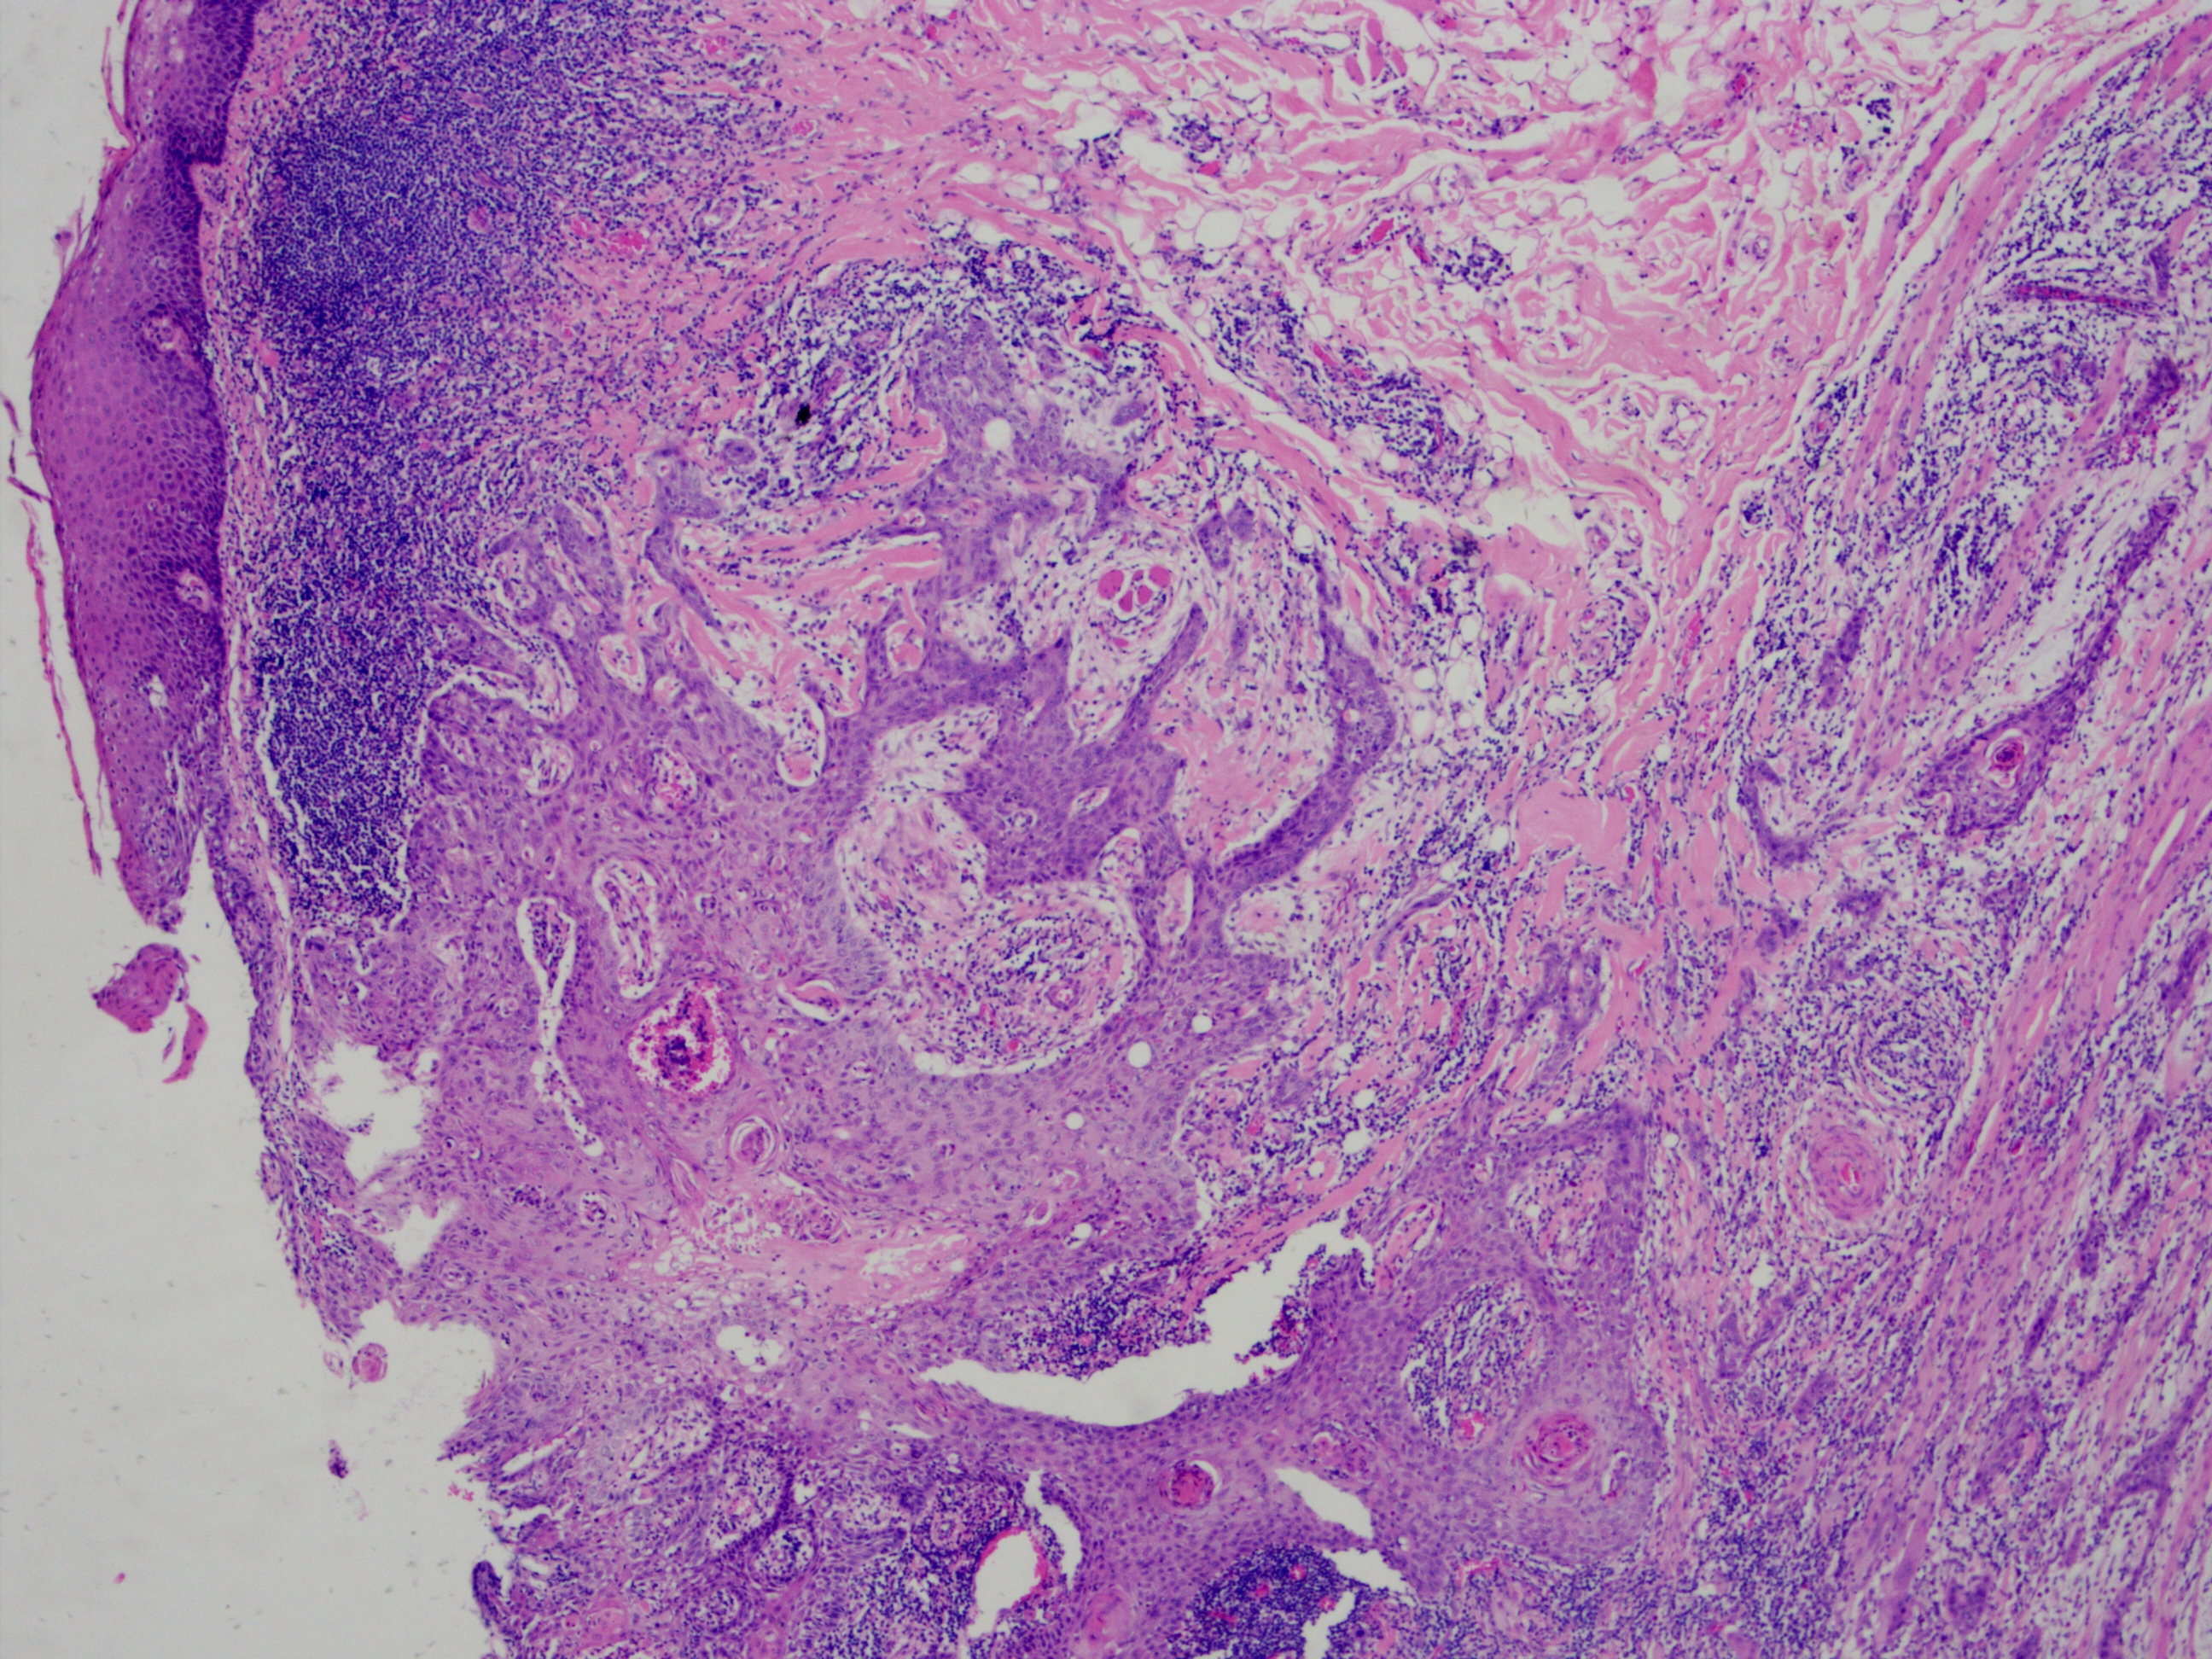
View 1: ×40.
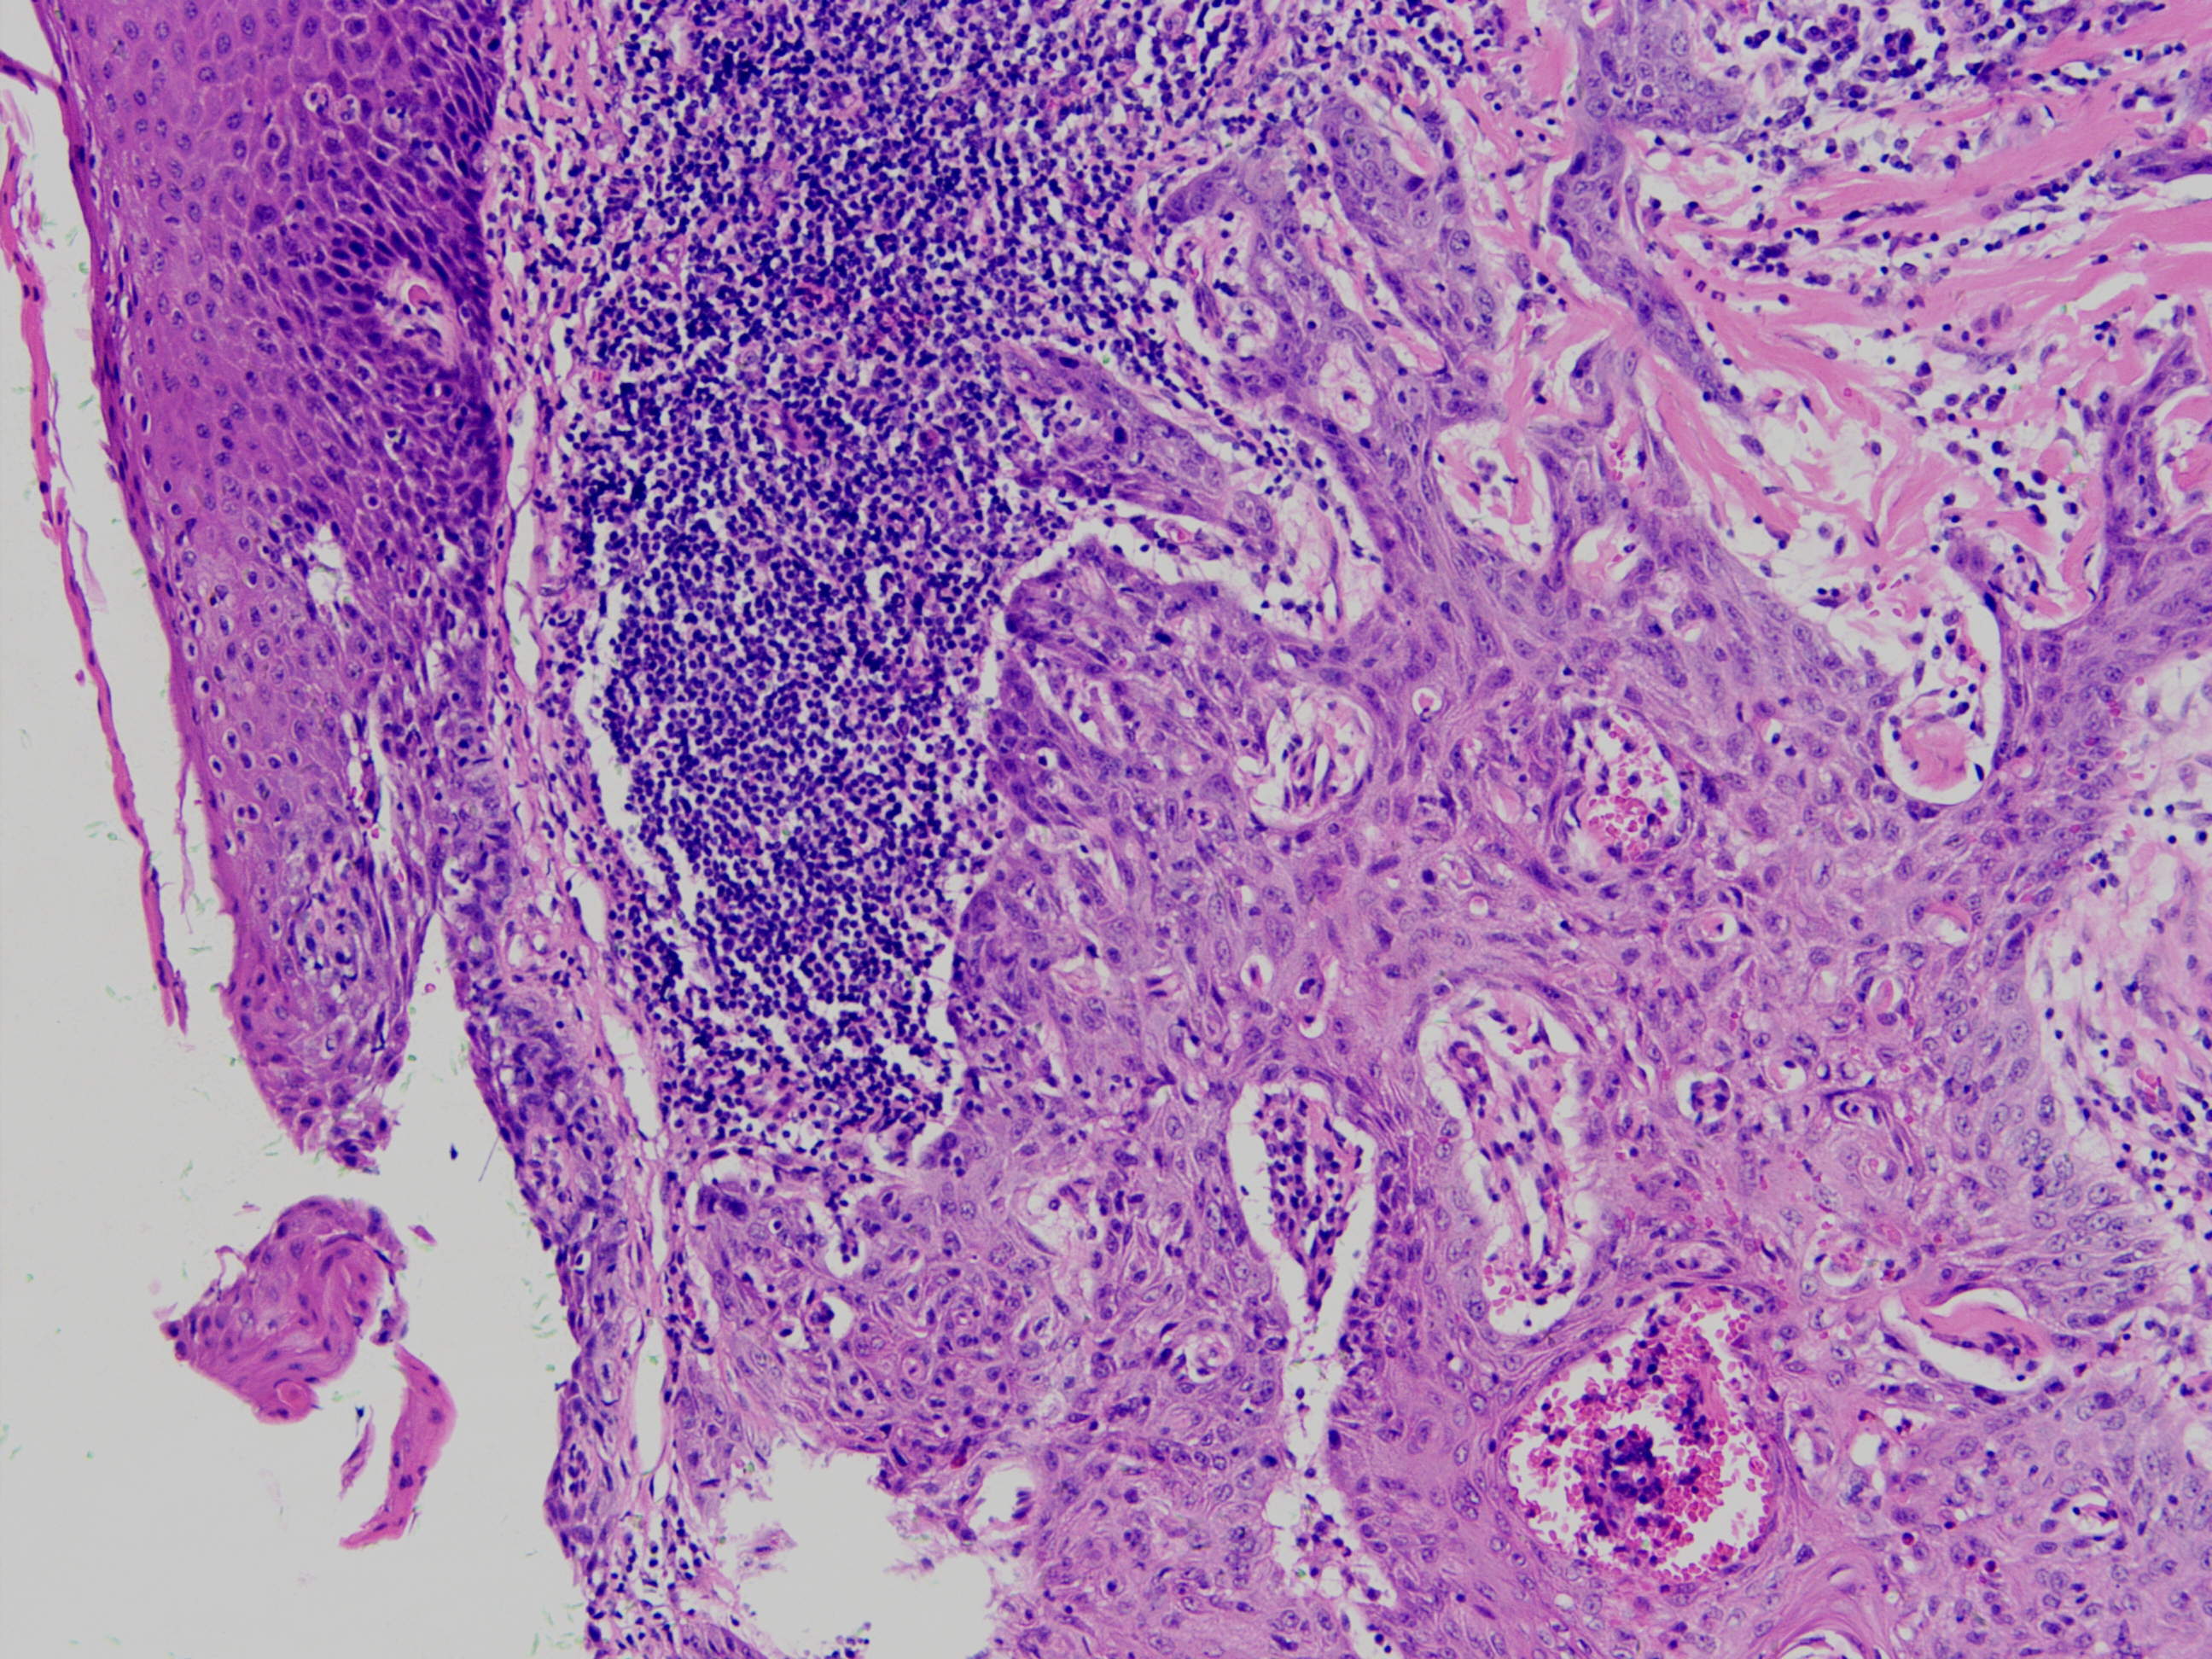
View 2: ×100.
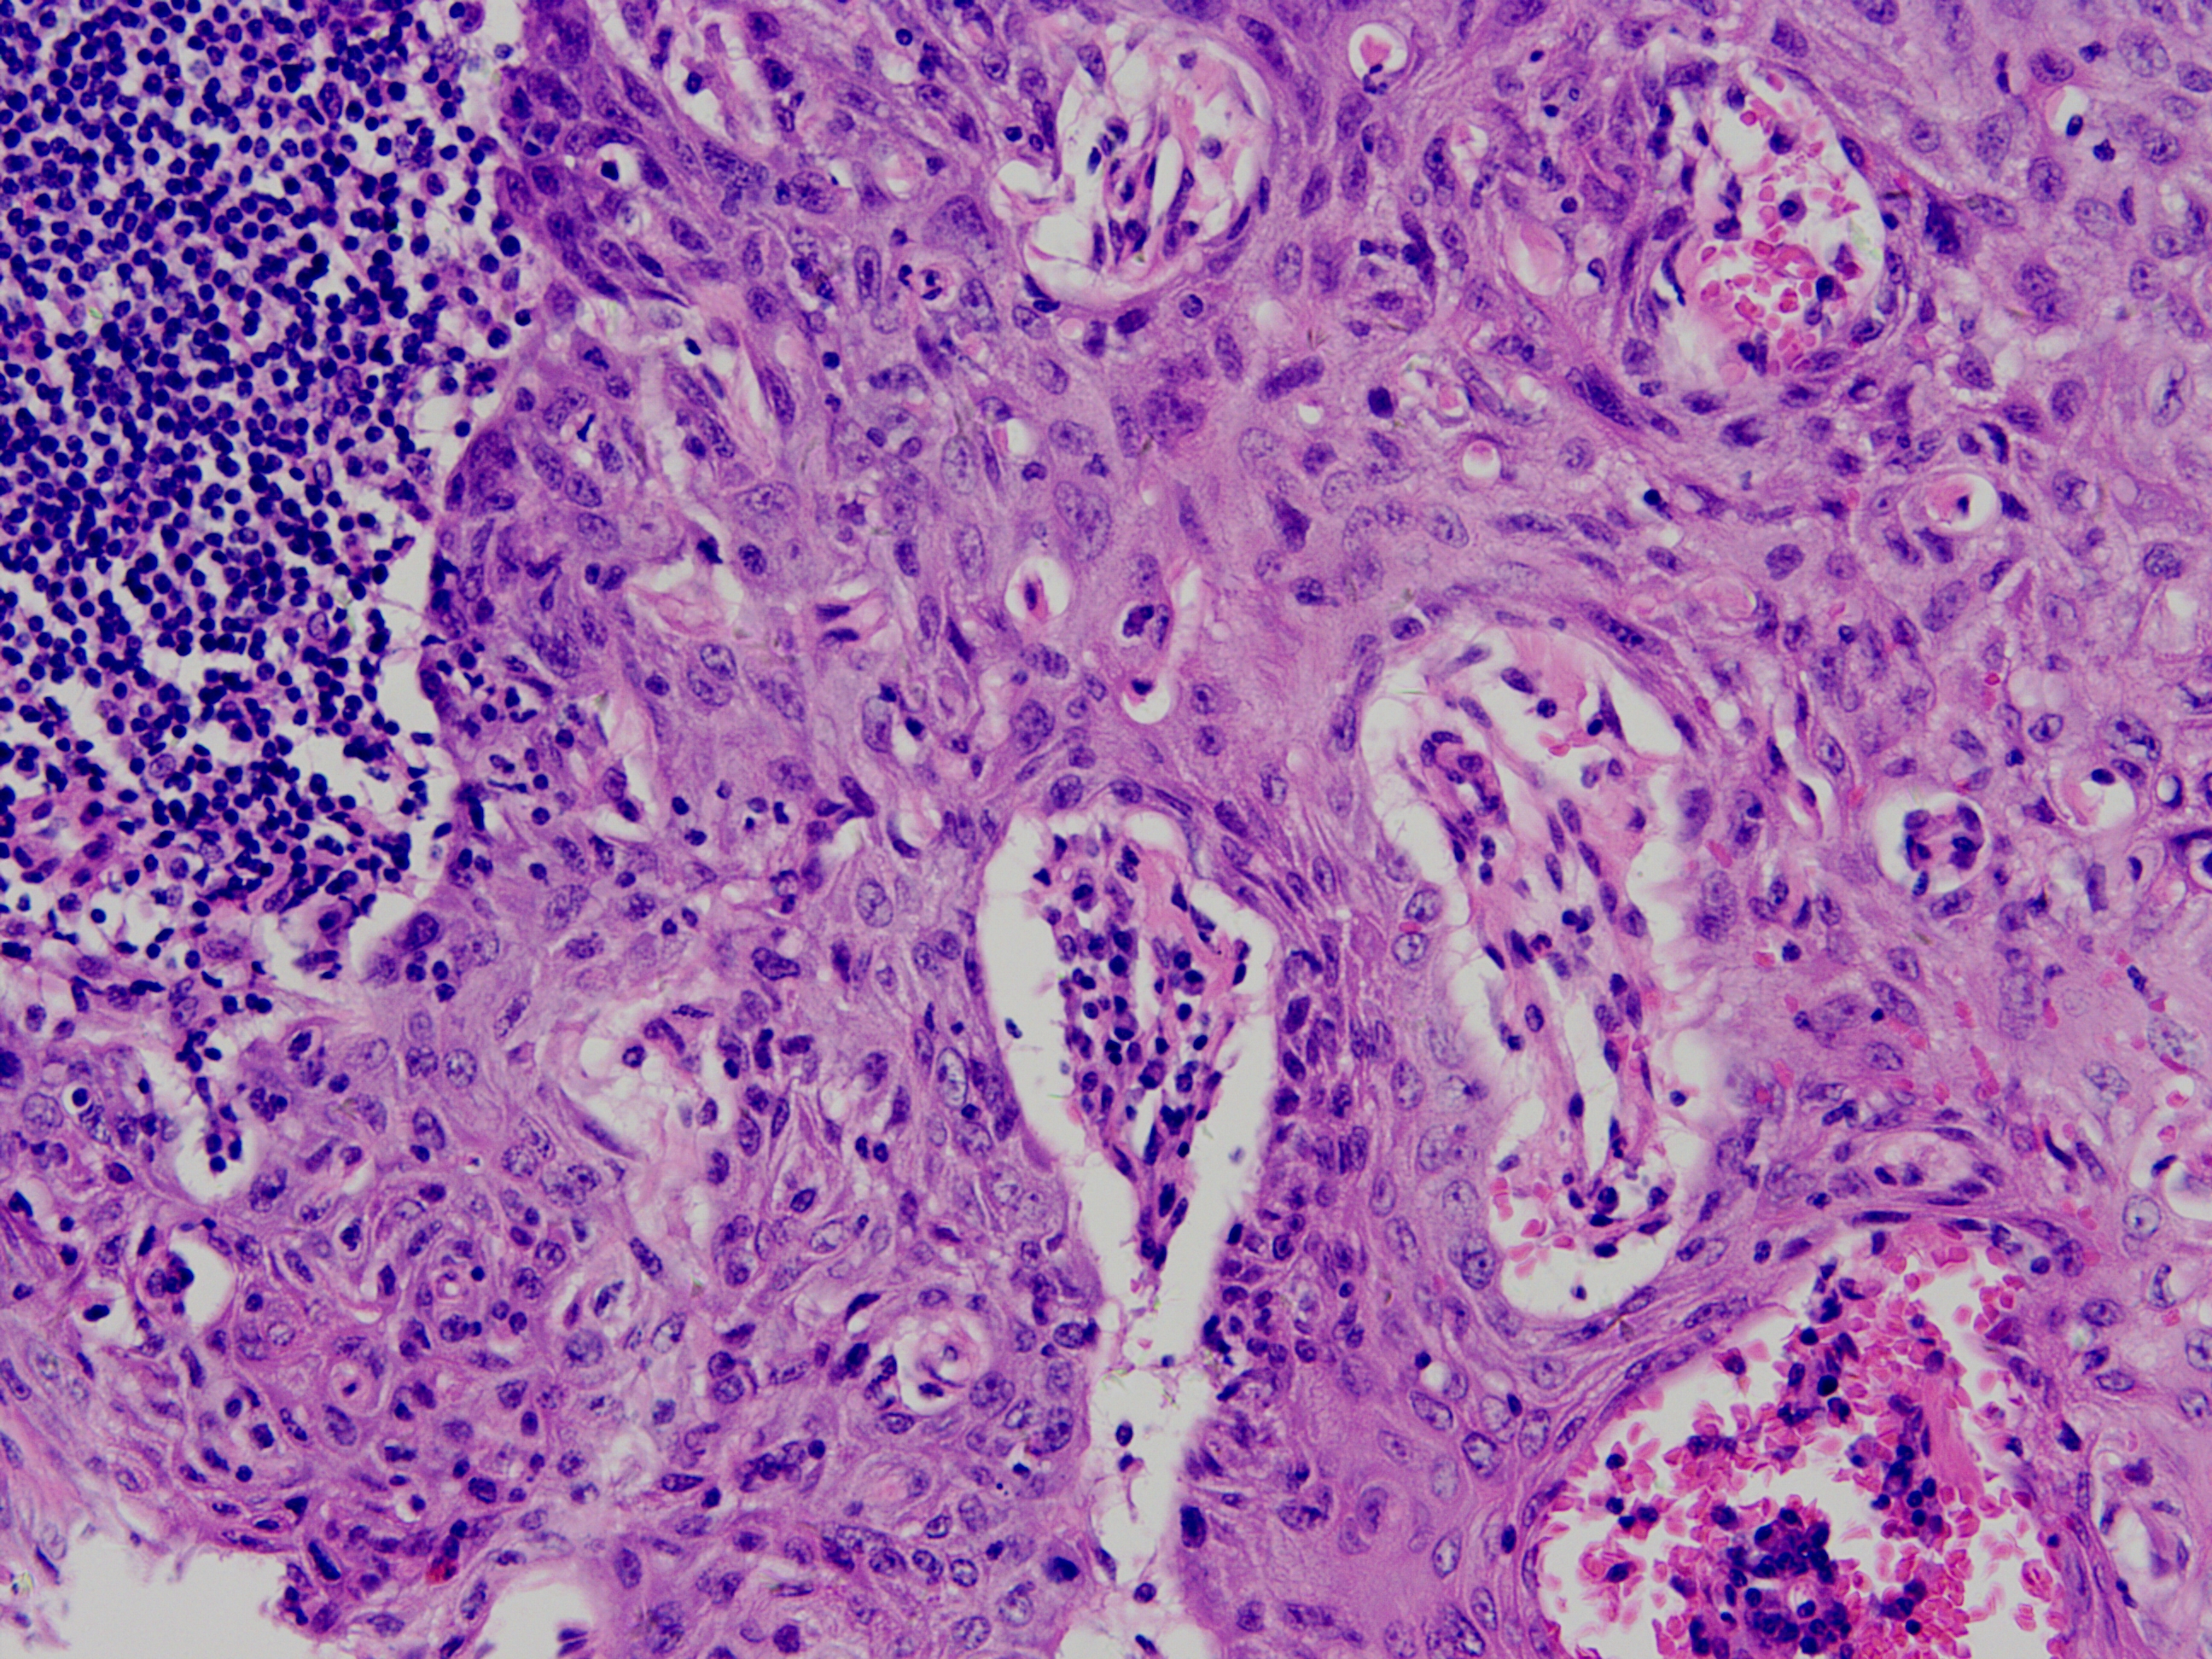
View 3: ×200.
Formalin-fixed, paraffin-embedded tissue from the buccal mucosa, stained with H&E; three views of one area from the lesion.
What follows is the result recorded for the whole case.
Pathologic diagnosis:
Squamous cell carcinoma, poorly differentiated.